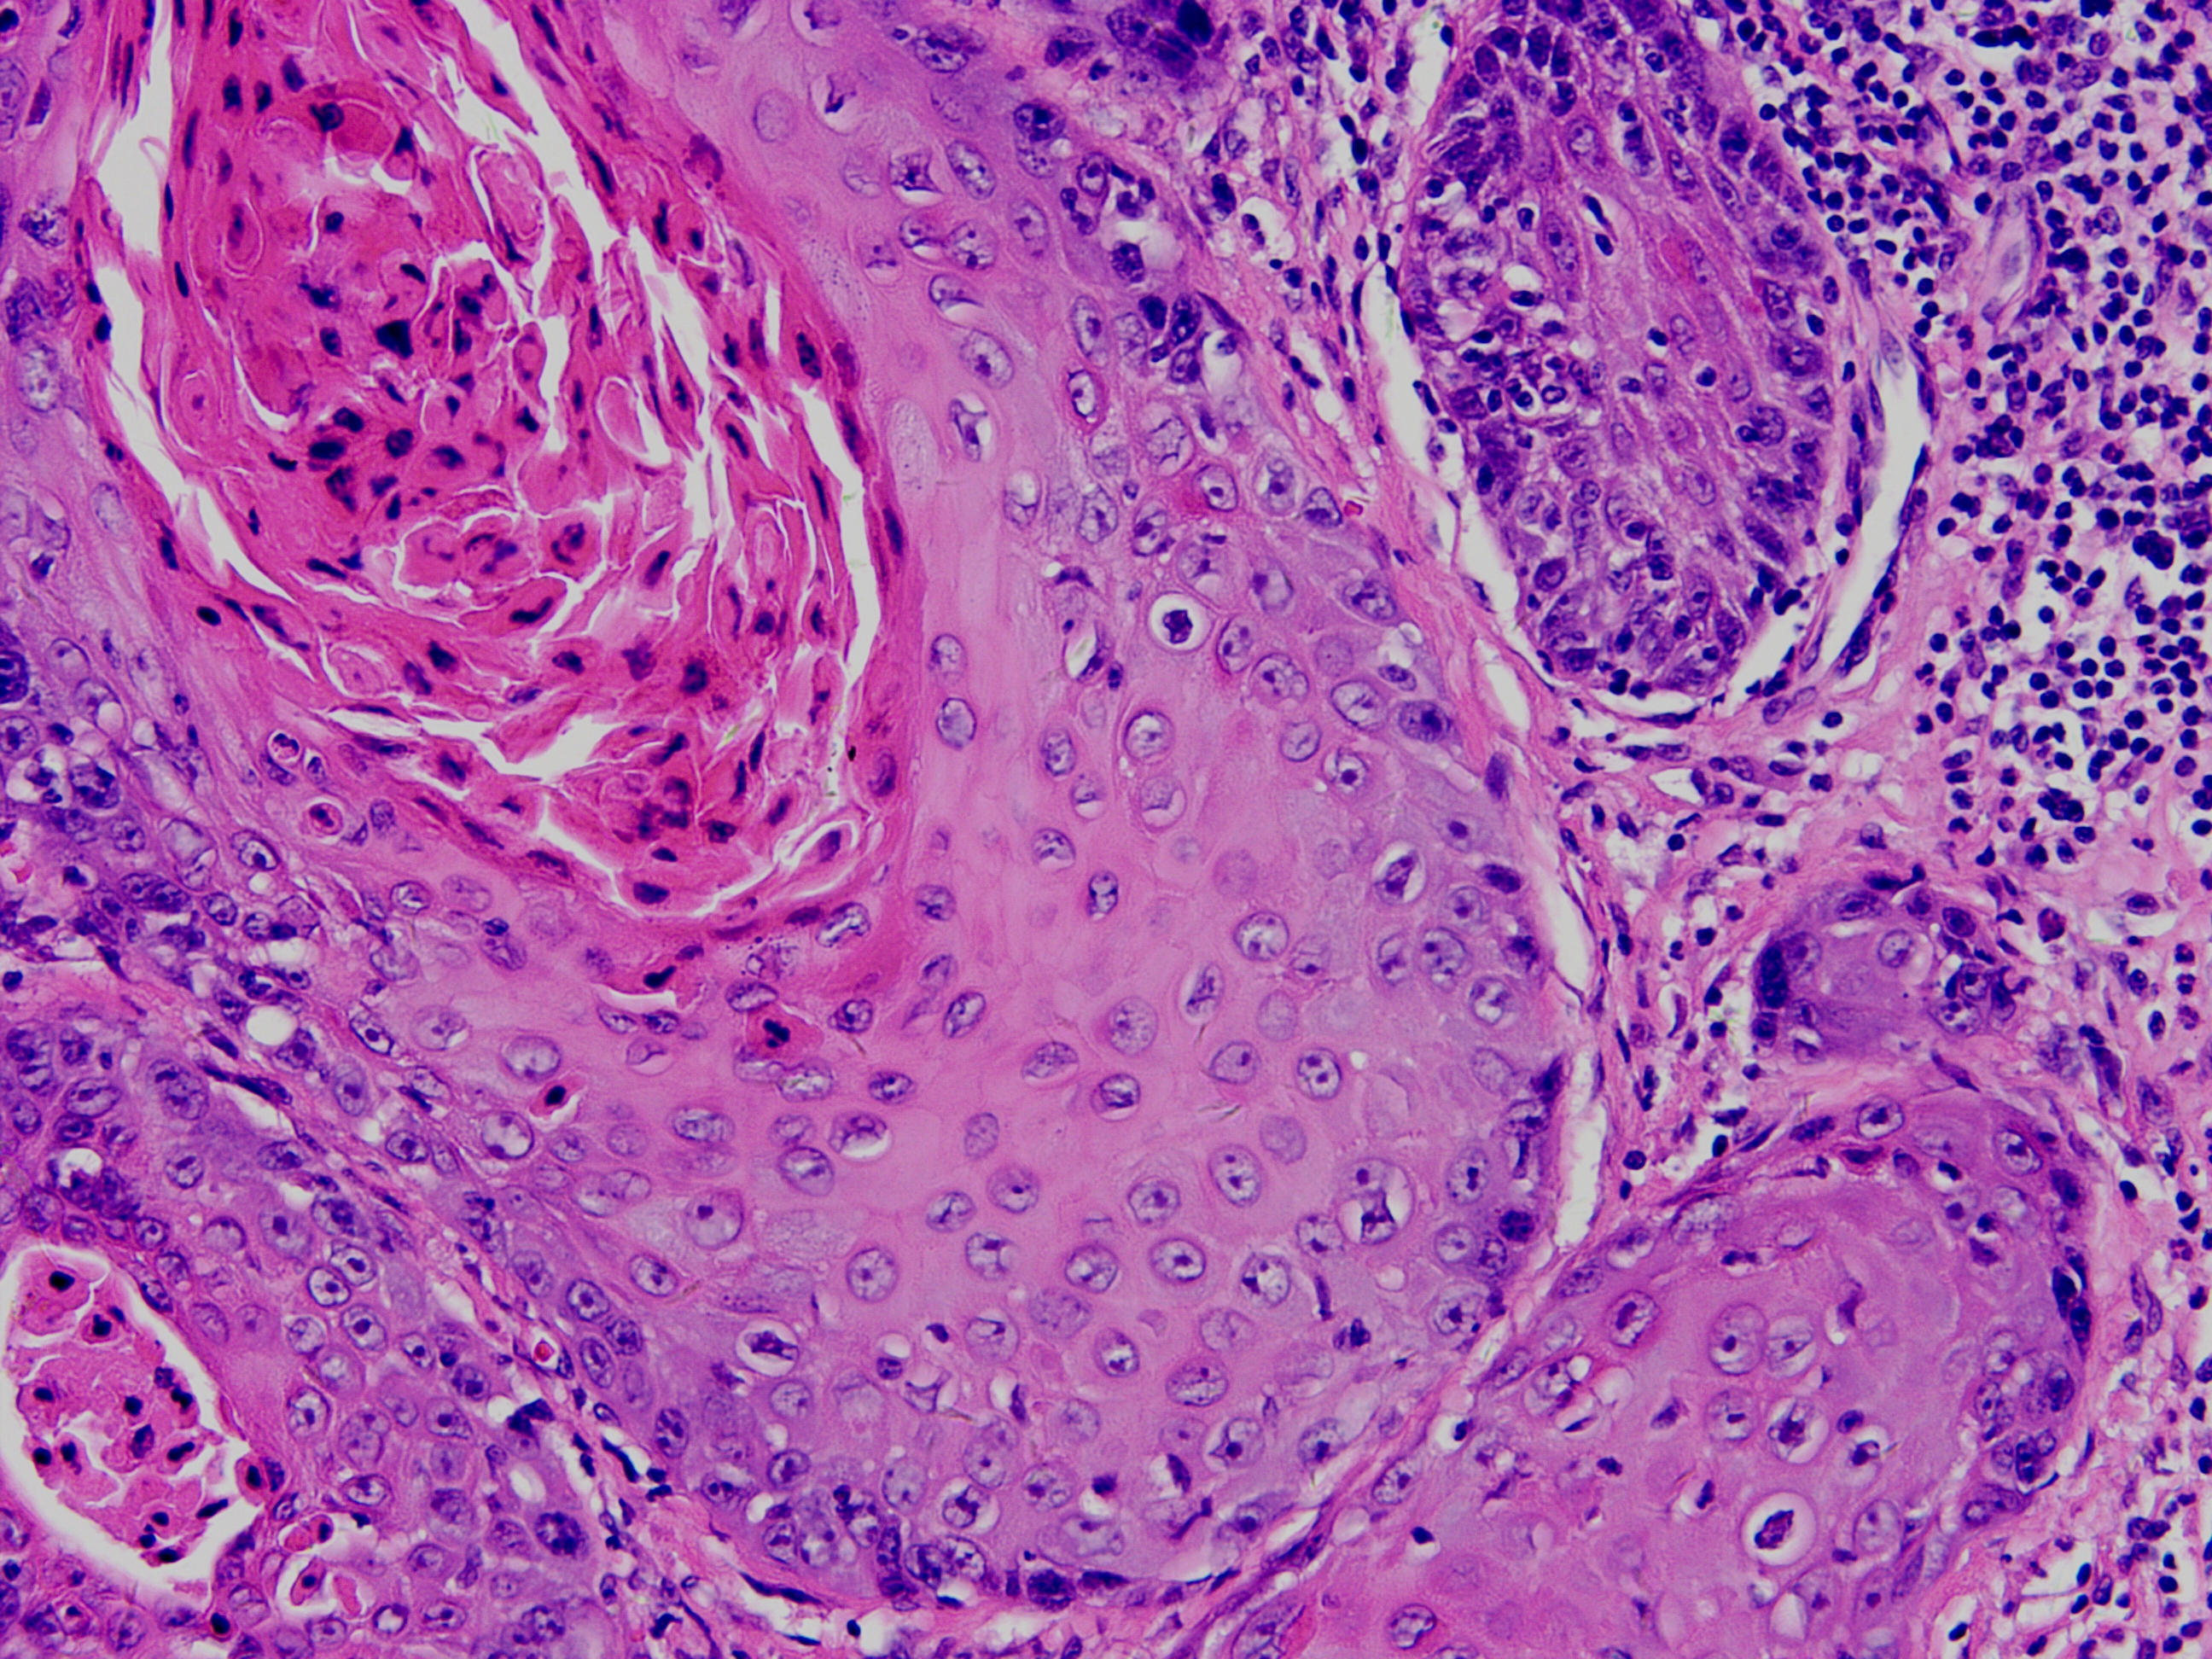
Above: ×200.
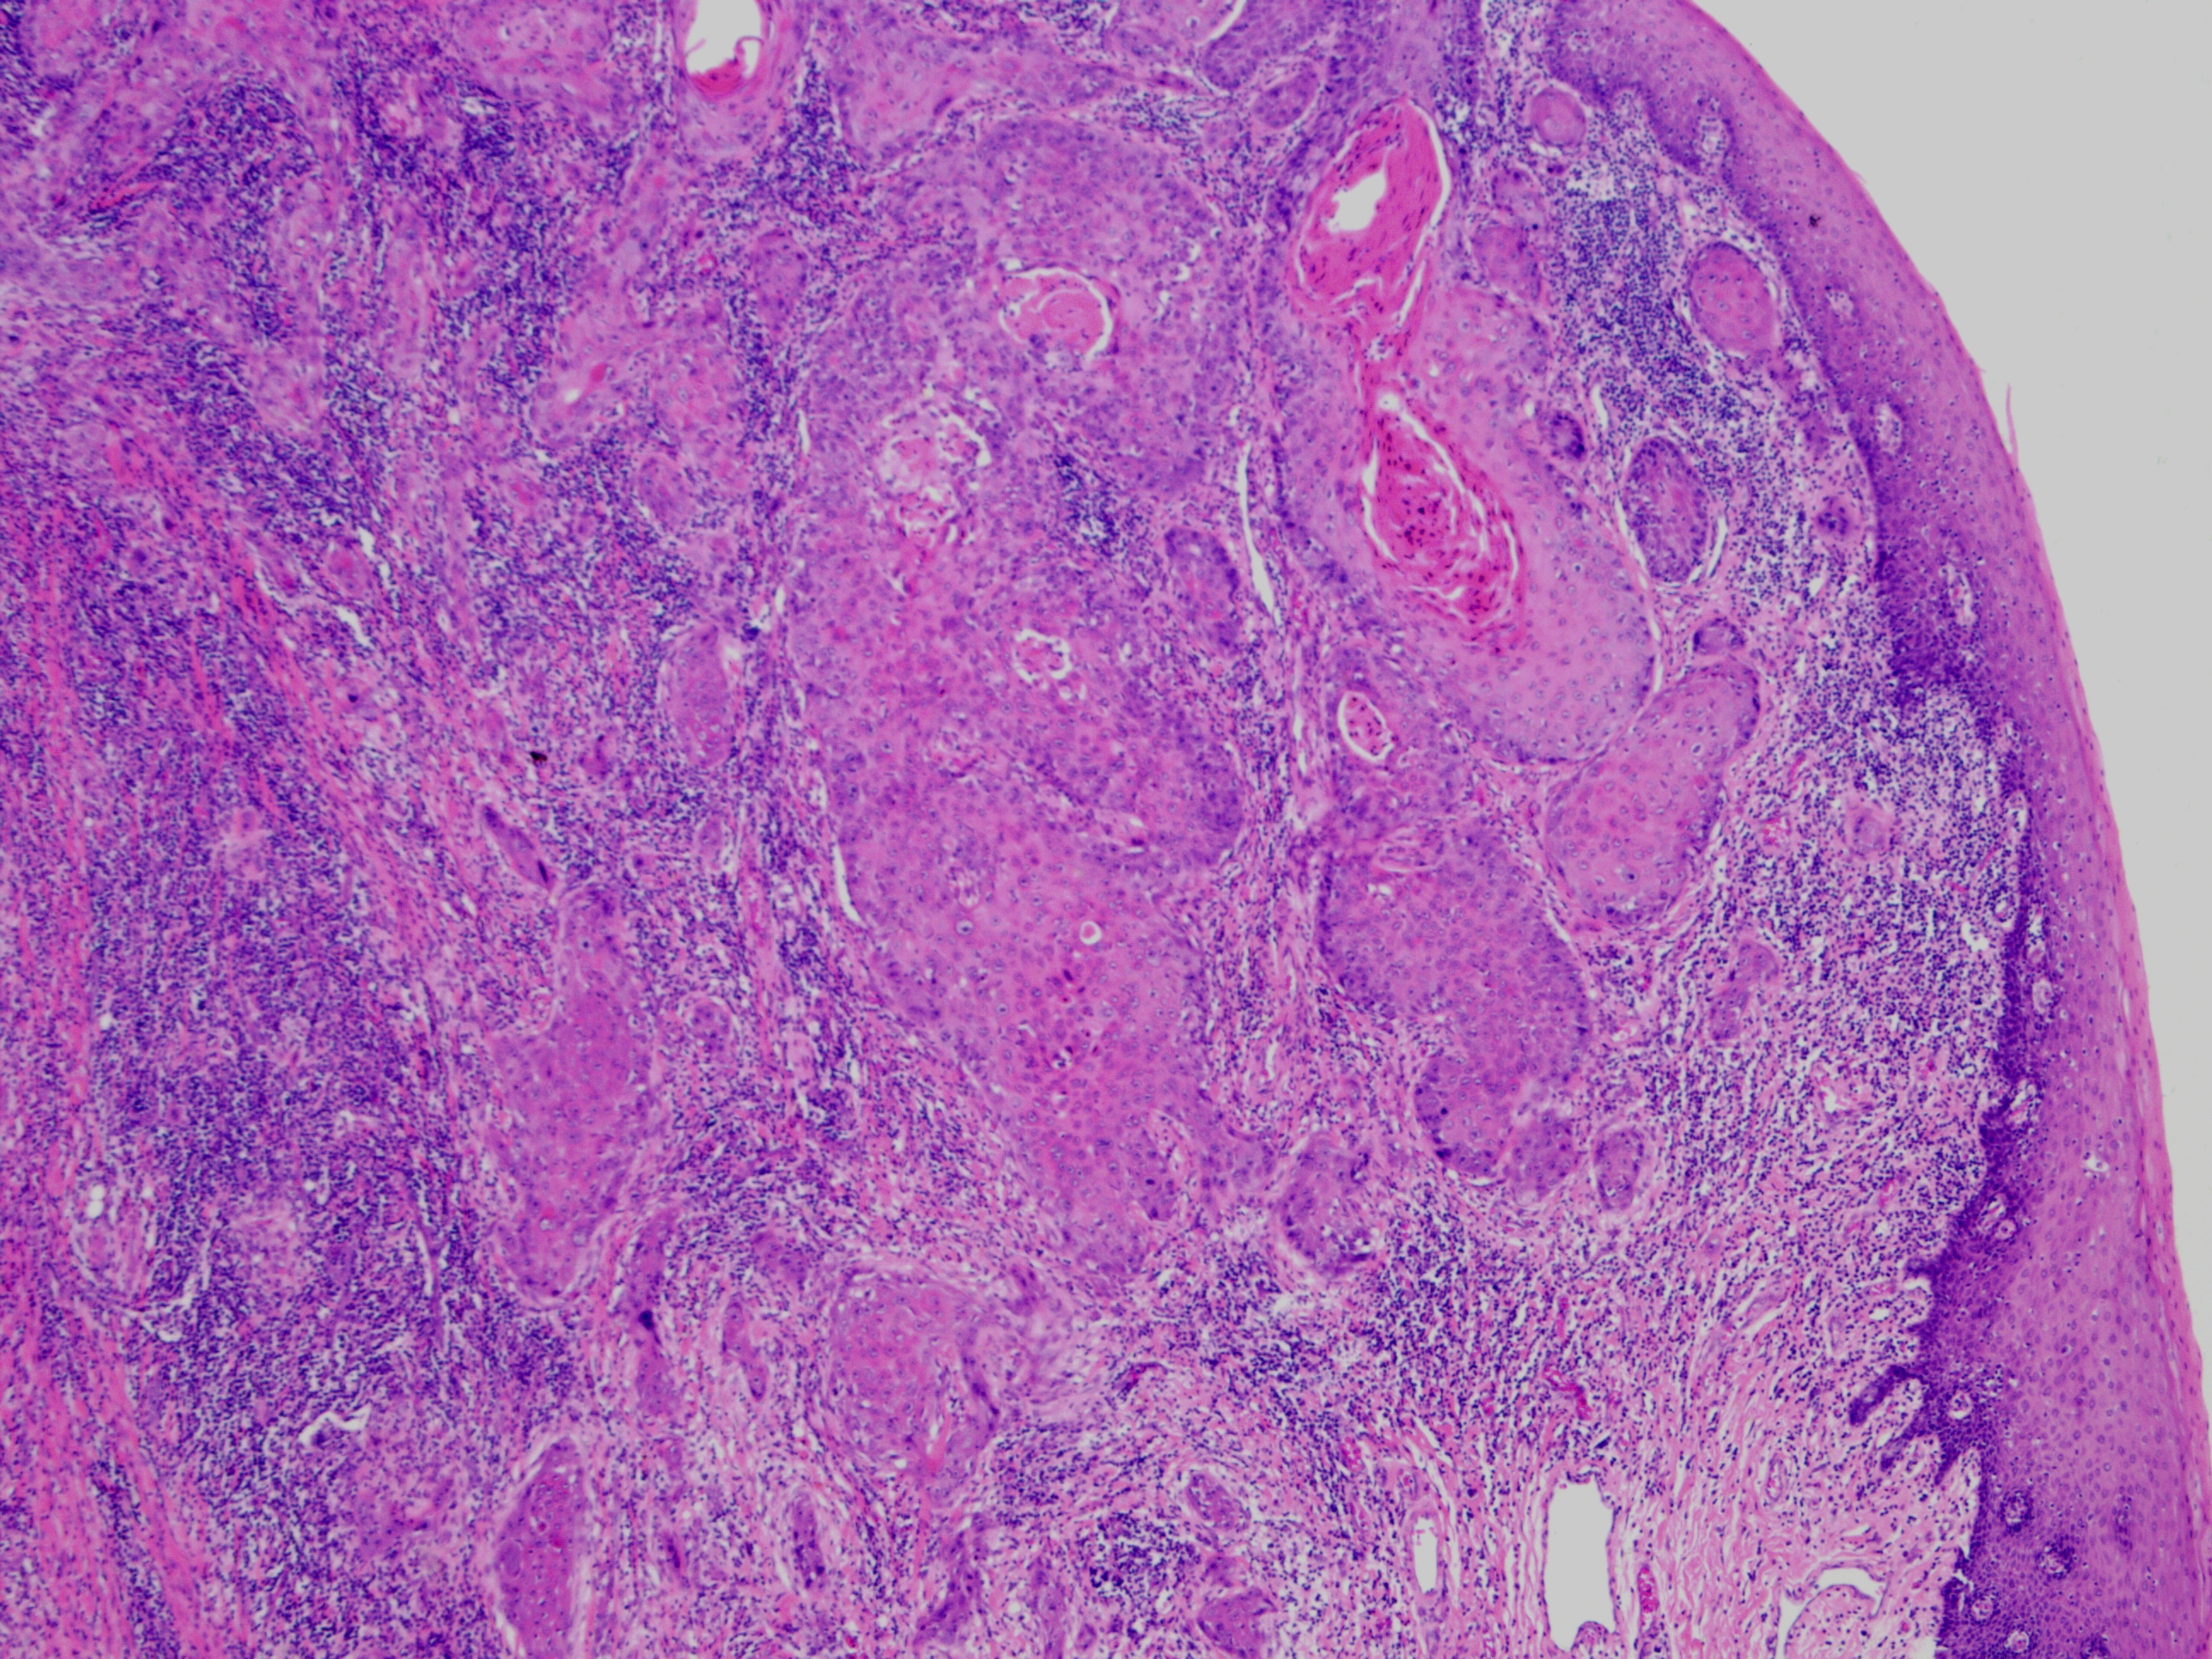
Above: ×40.
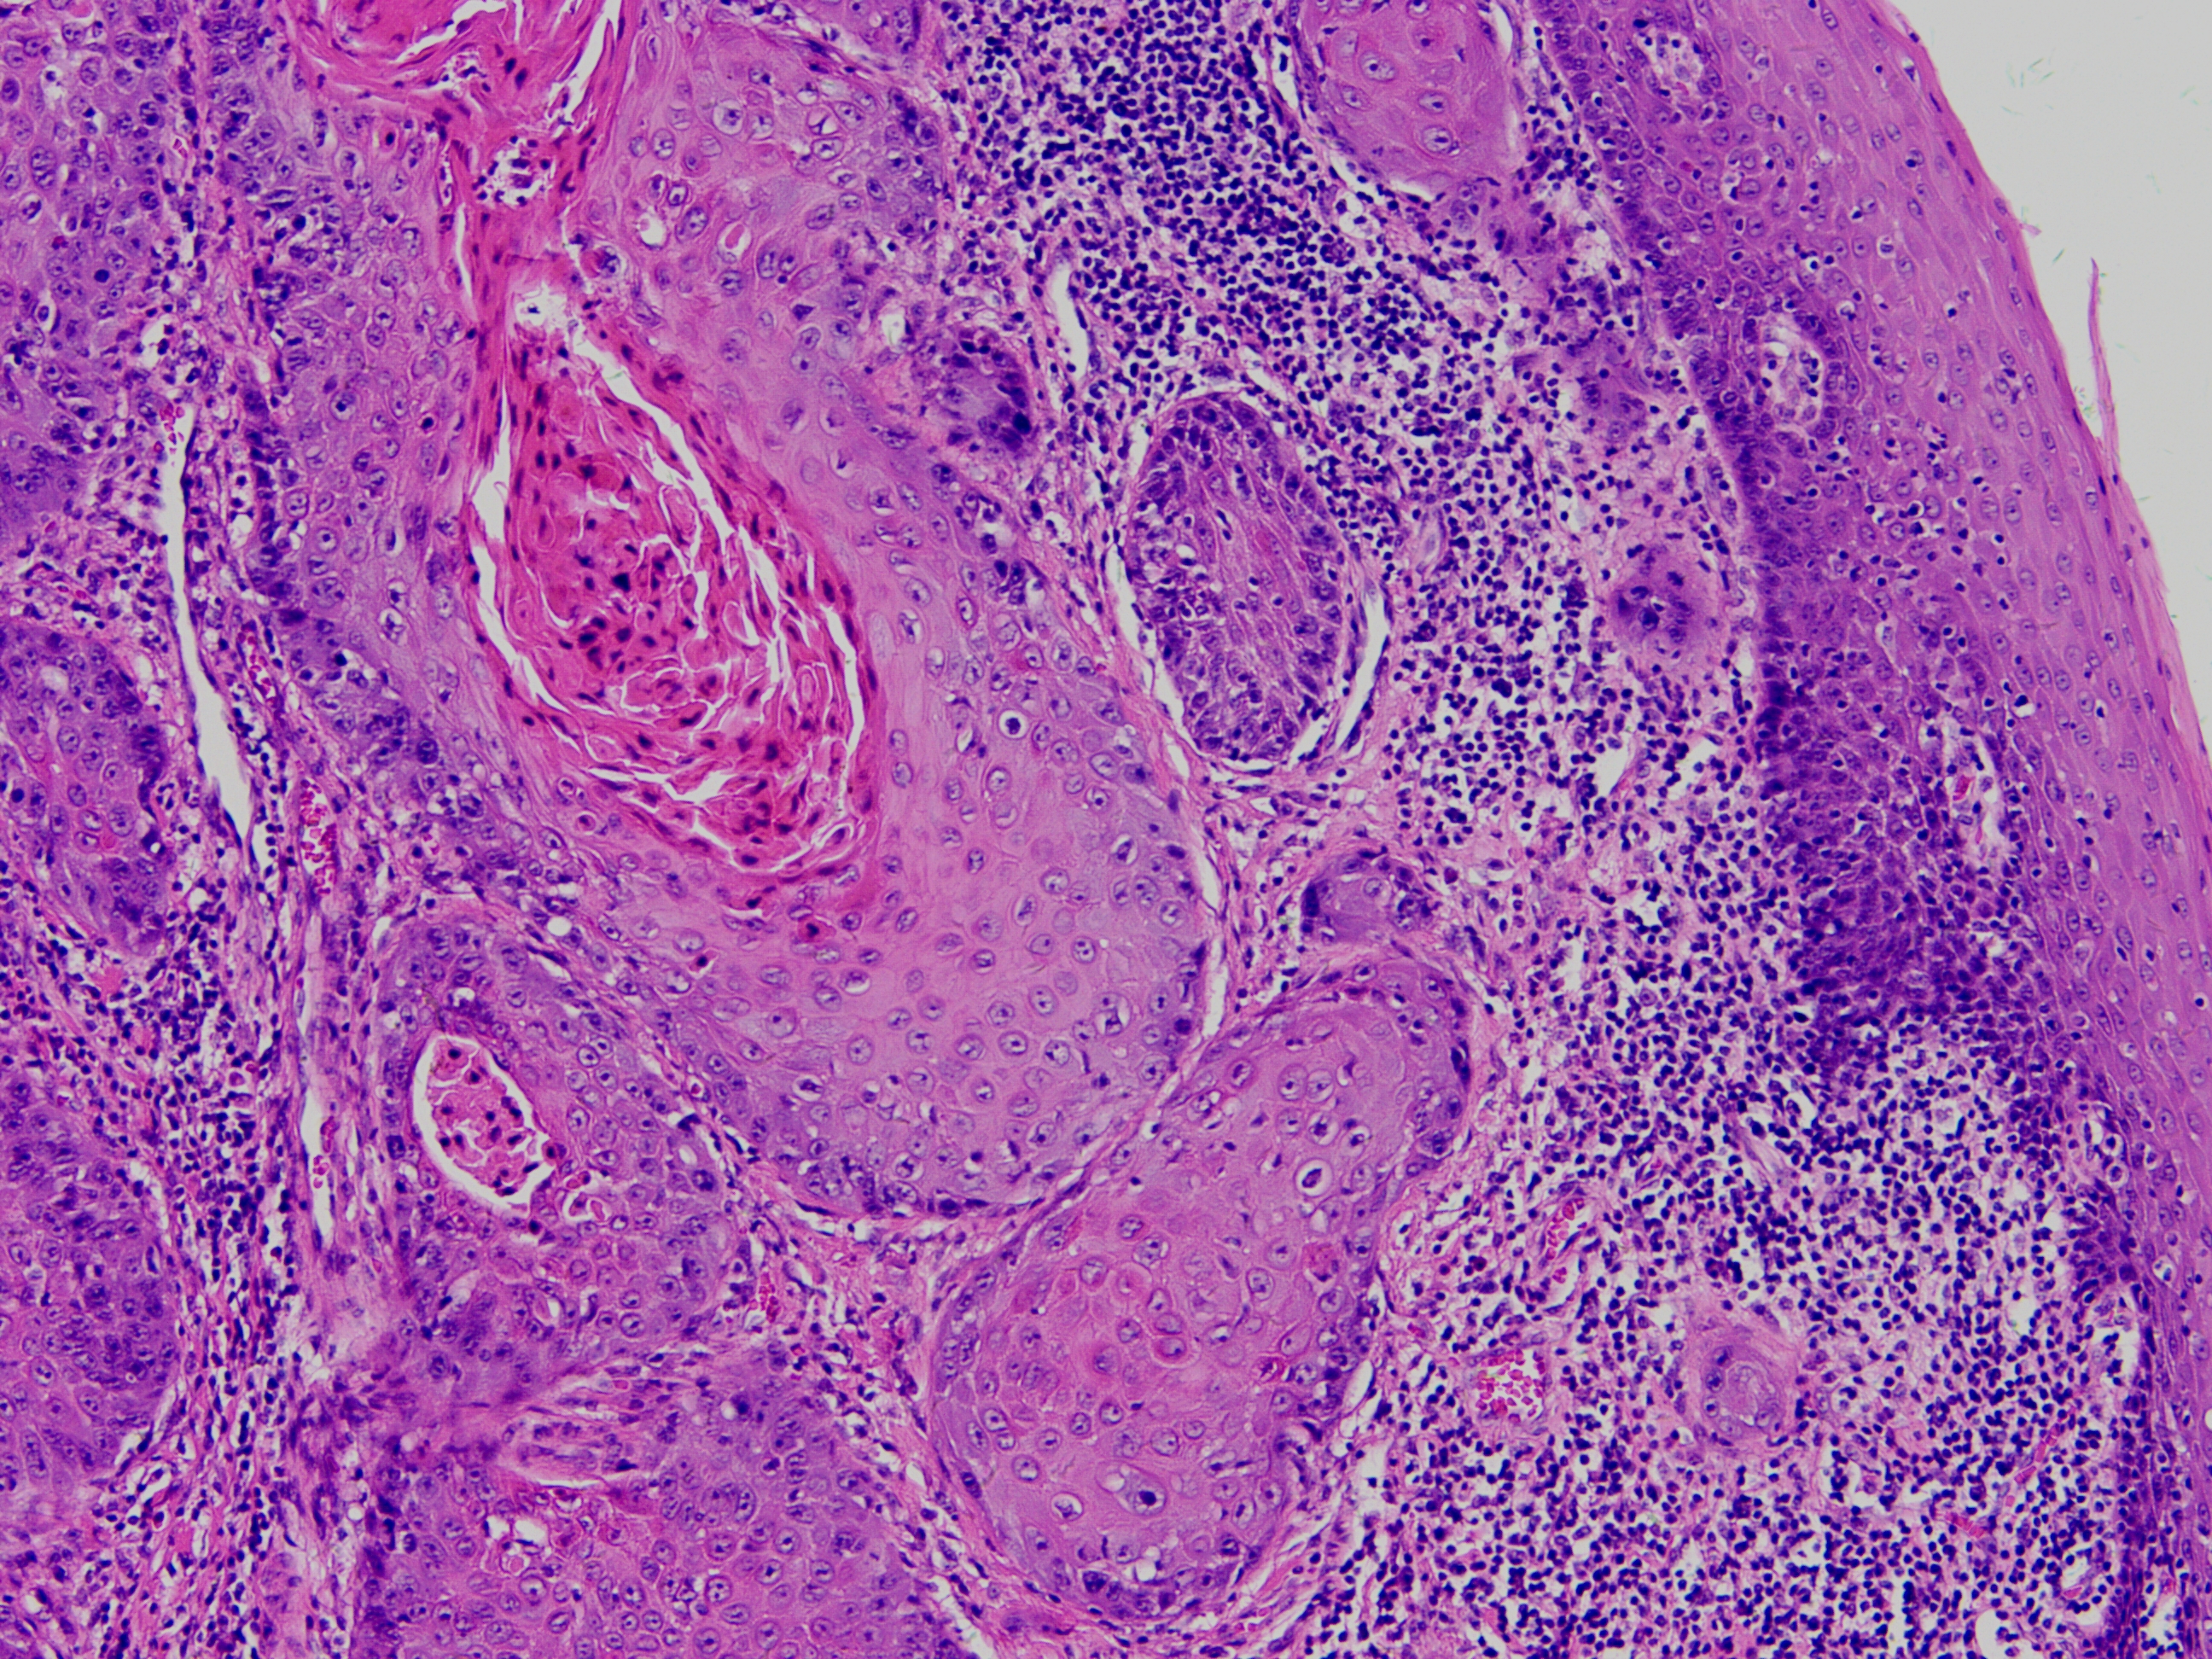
Above: ×100.
H&E-stained tissue from a patient who had surgery for a lesion of the tongue. The photos show the tumor.
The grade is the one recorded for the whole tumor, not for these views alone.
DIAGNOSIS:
Squamous cell carcinoma, moderately differentiated.